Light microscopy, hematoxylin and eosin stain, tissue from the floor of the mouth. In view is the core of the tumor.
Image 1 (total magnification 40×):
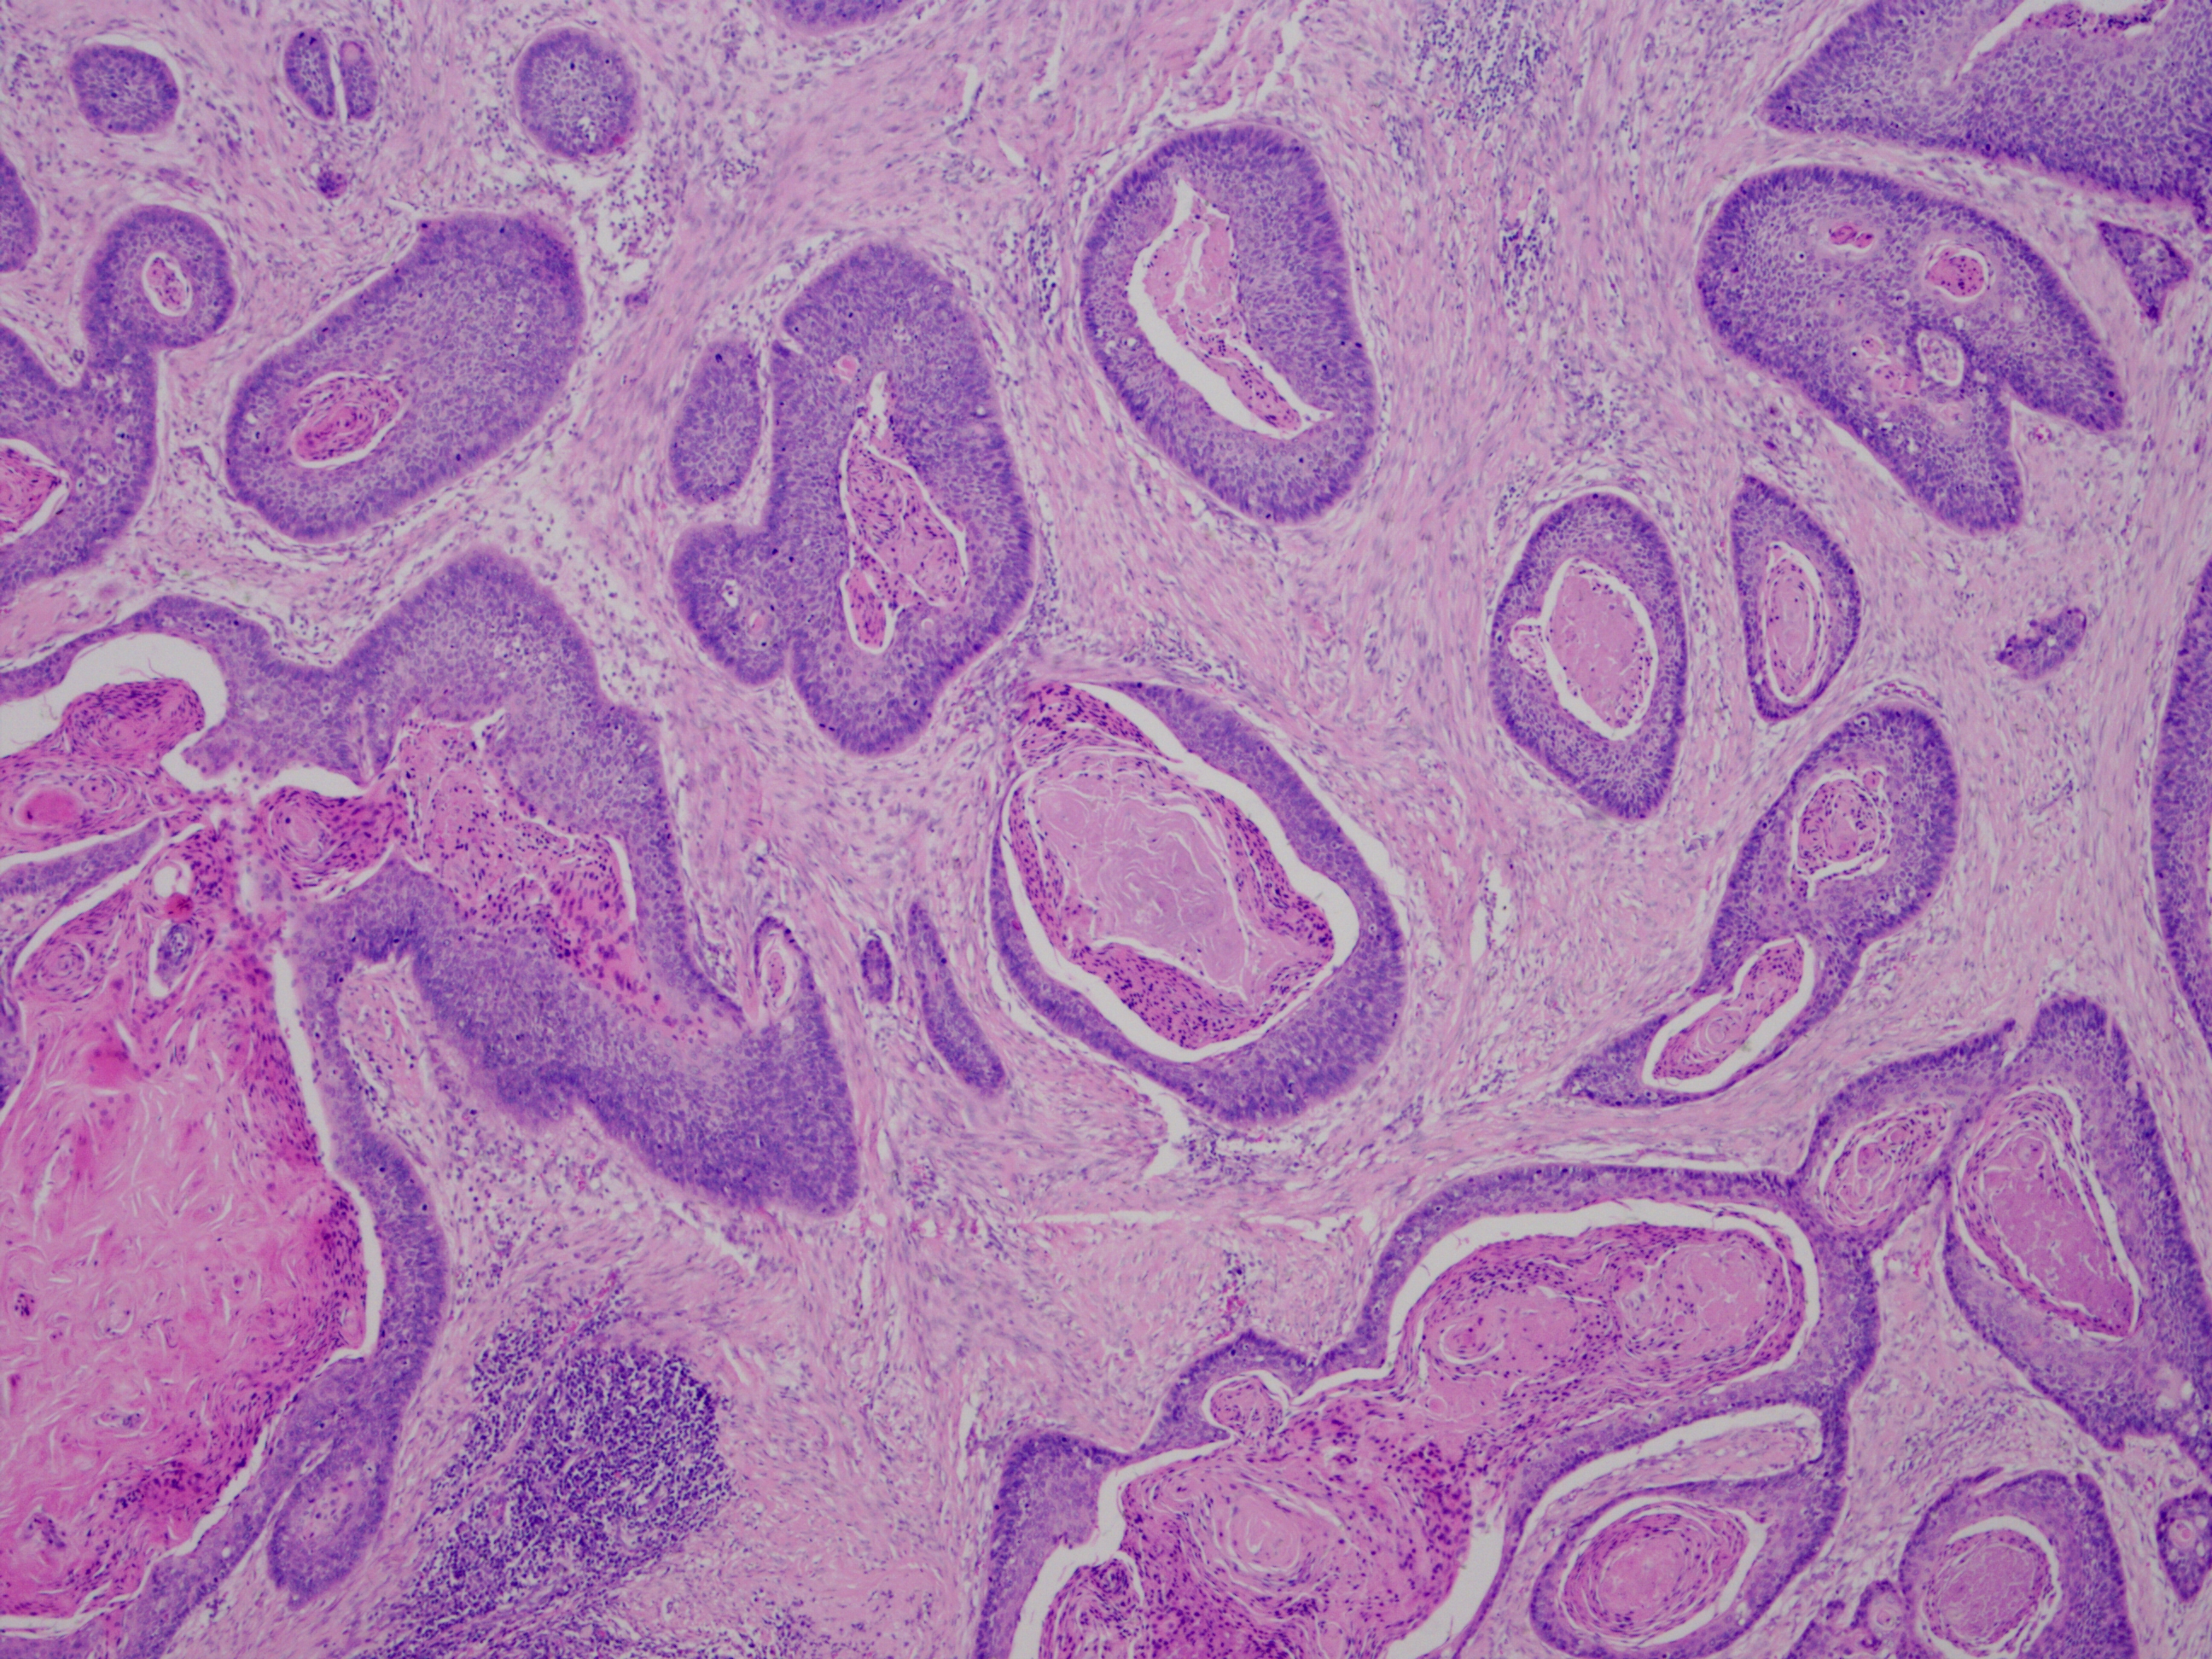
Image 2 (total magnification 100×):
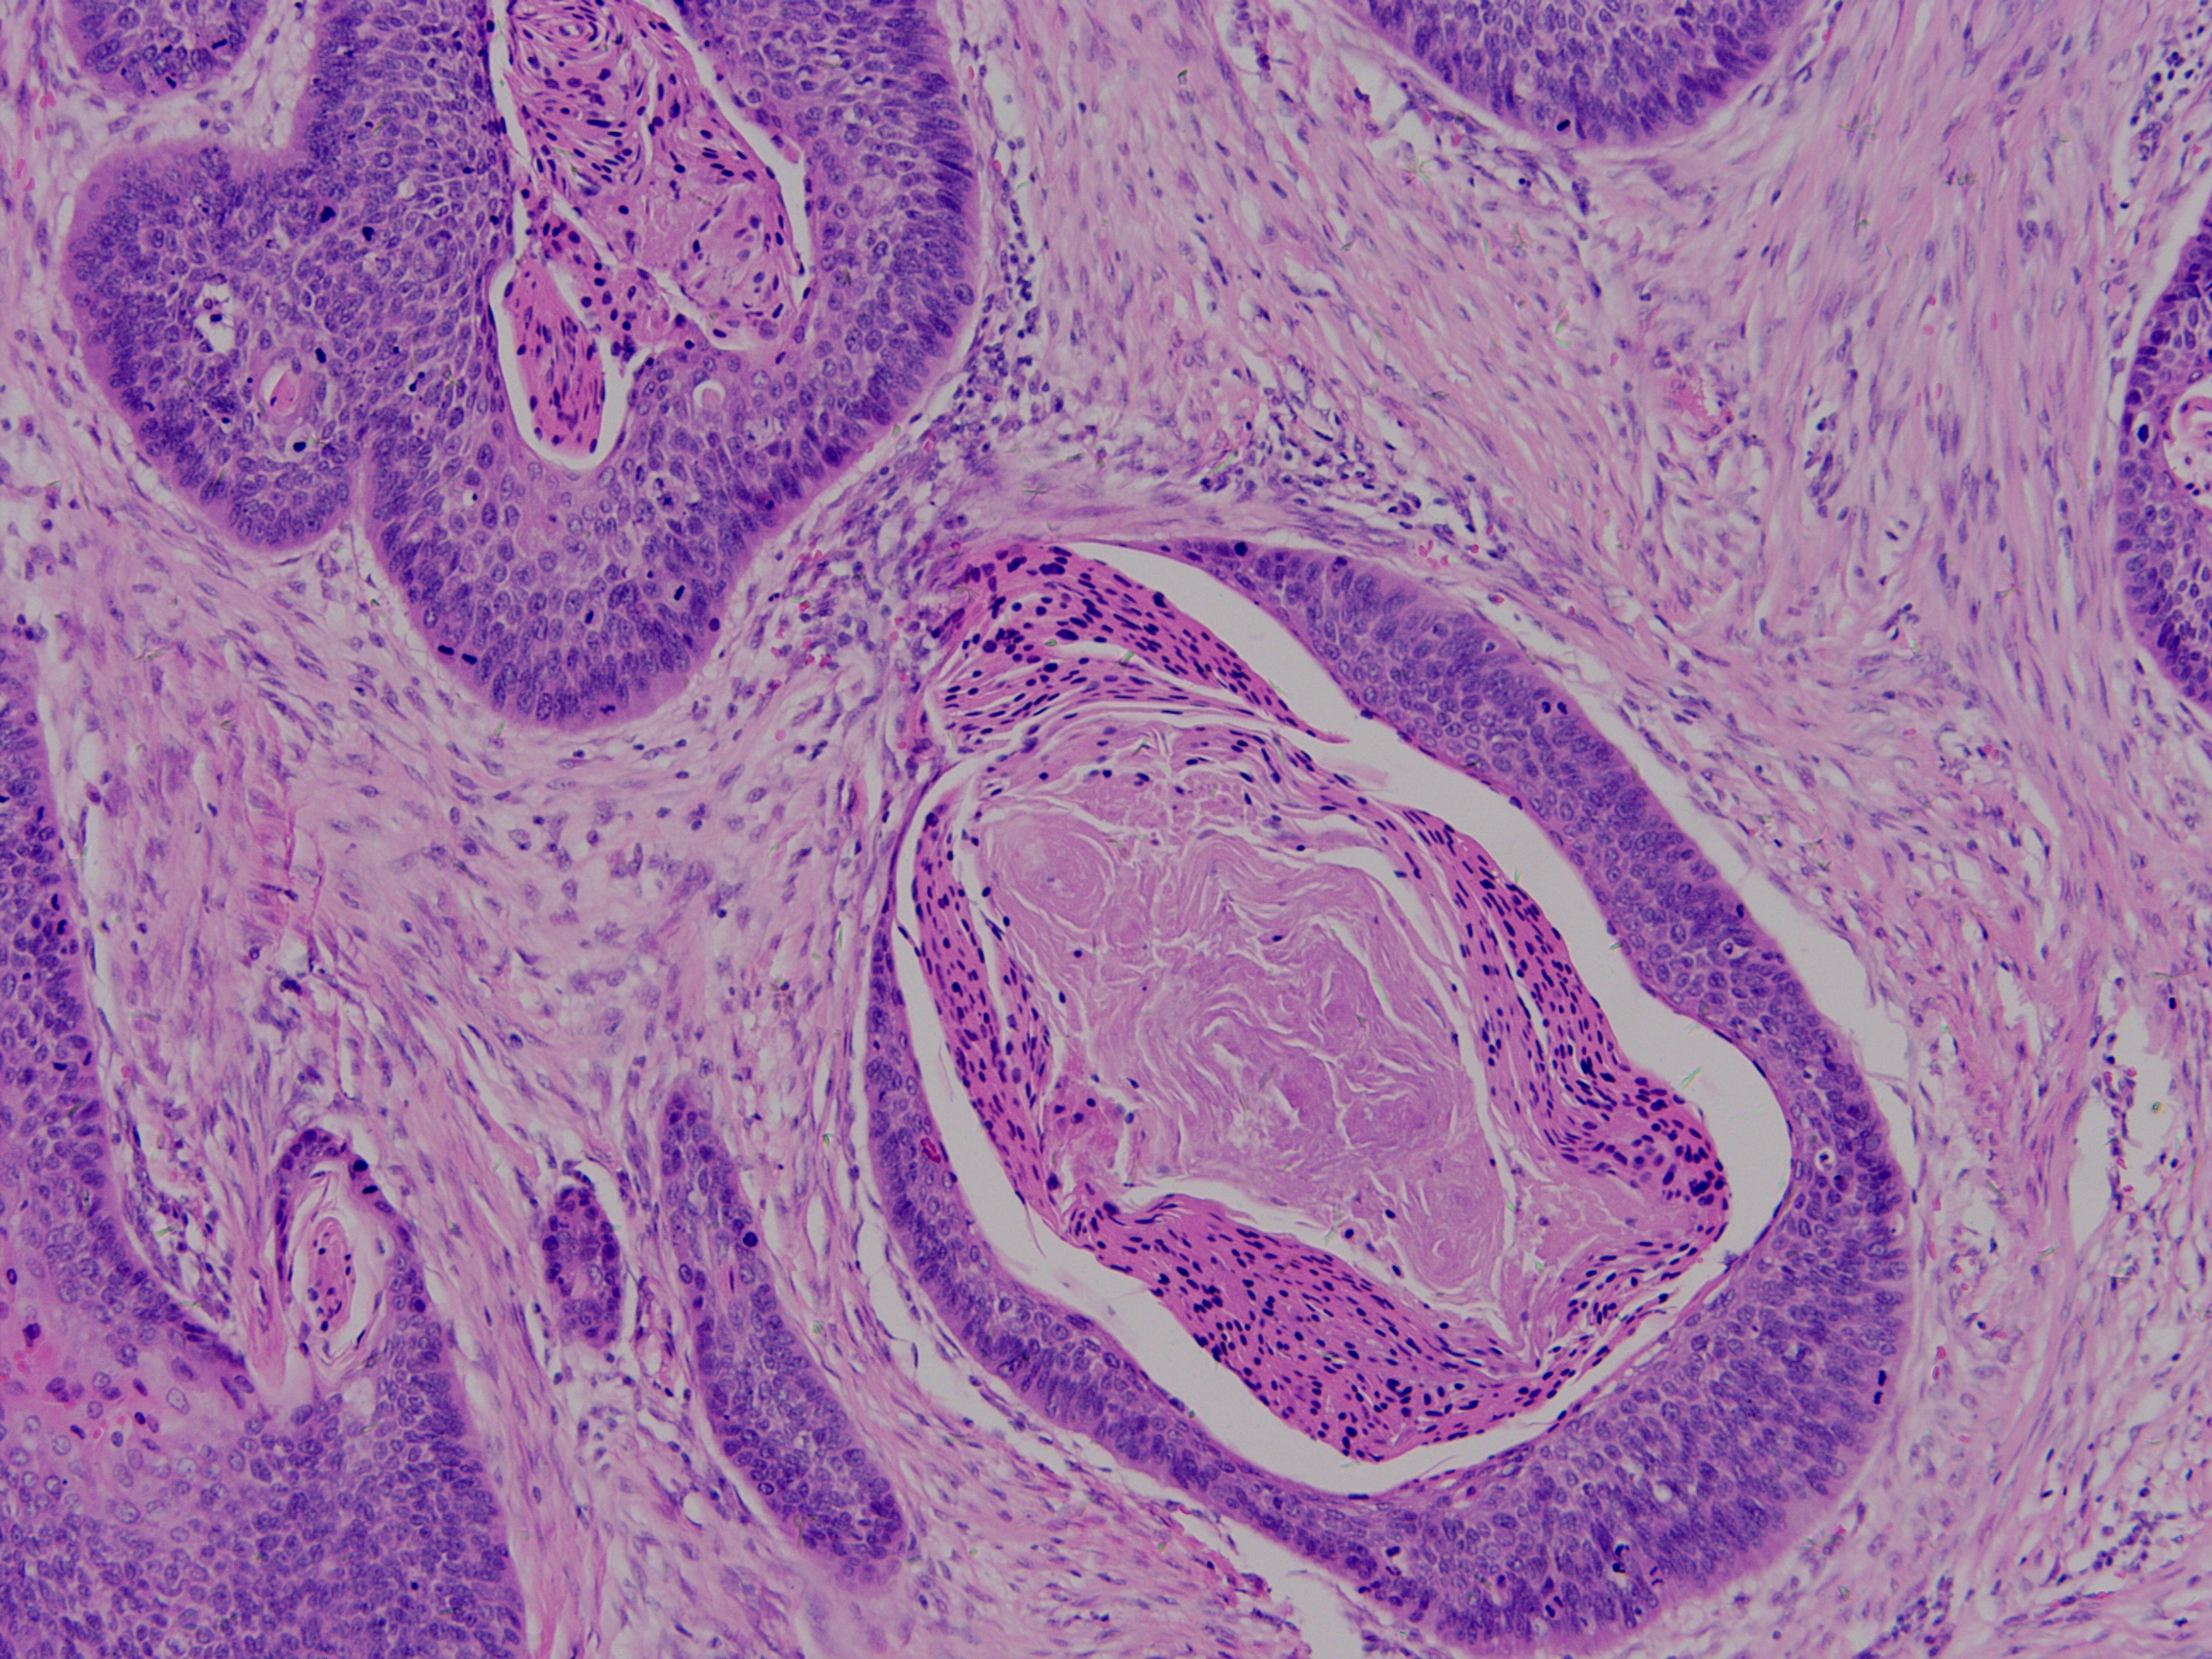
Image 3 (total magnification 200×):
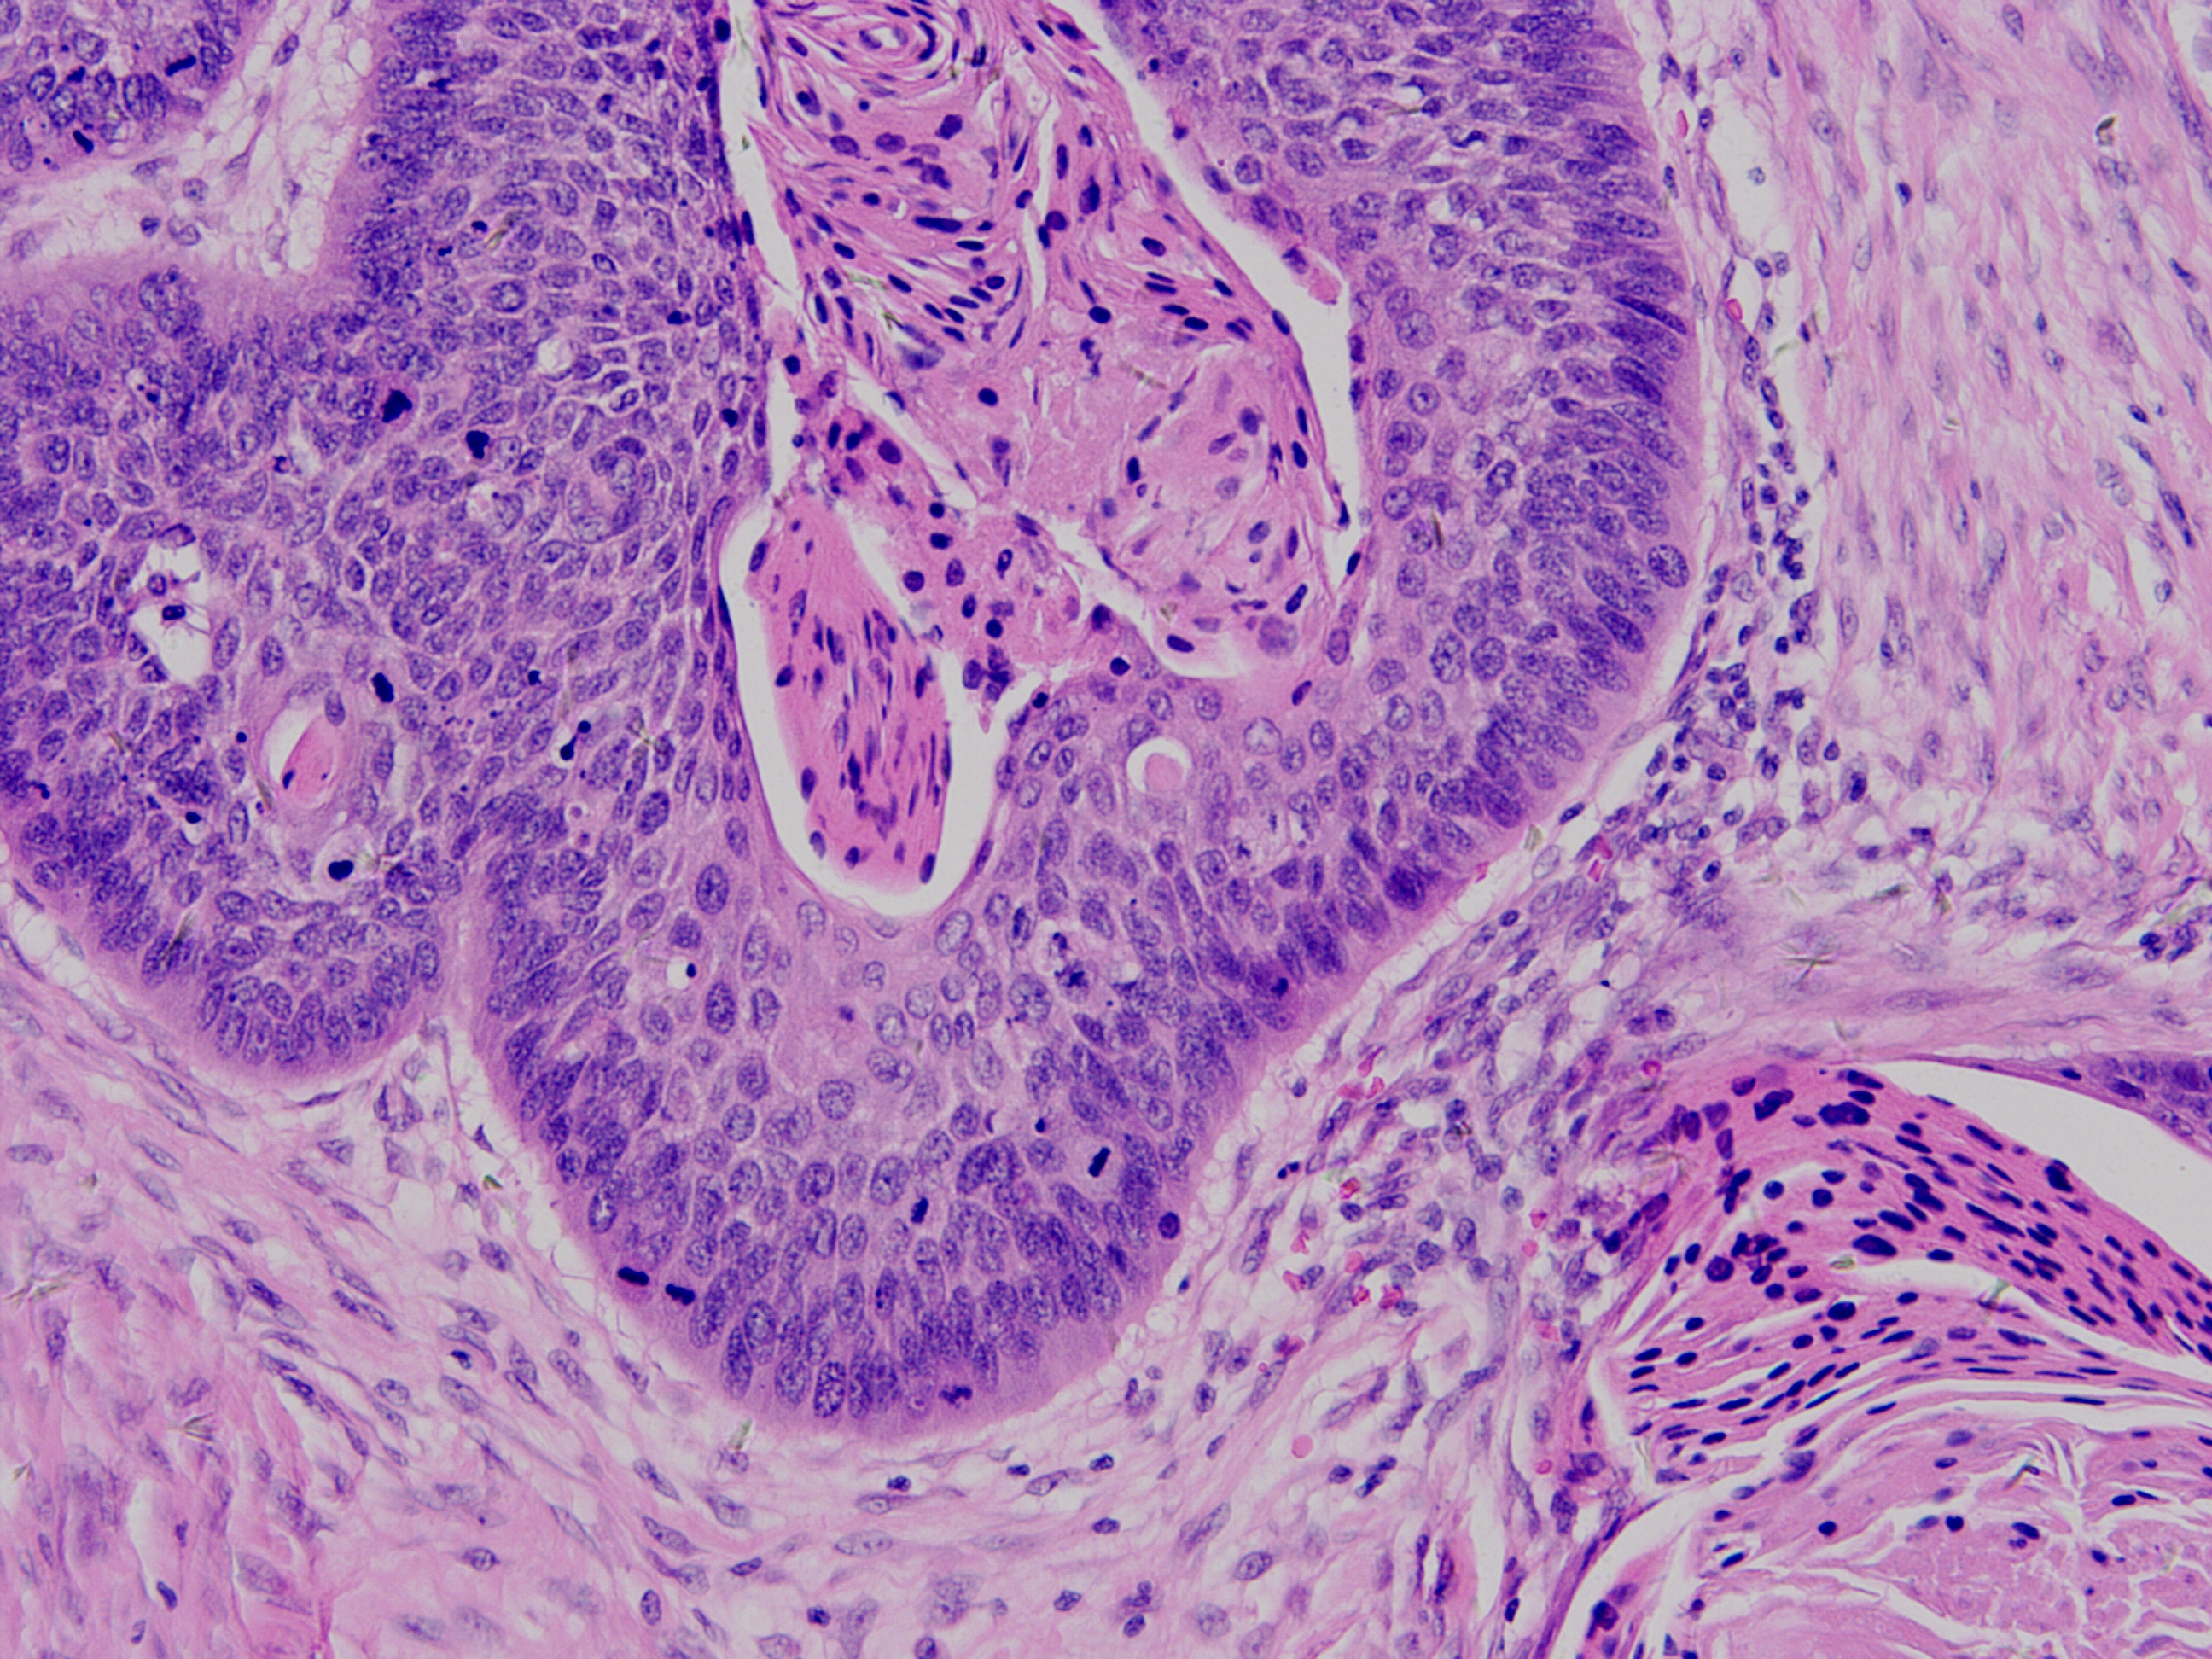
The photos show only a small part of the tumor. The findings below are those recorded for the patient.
Diagnosis: squamous cell carcinoma
Histologic grade: well differentiated
Intravascular tumor emboli: not recorded
Perineural invasion (PNI): not recorded
Regional lymph node metastasis: not recorded
Surgical margin: negative